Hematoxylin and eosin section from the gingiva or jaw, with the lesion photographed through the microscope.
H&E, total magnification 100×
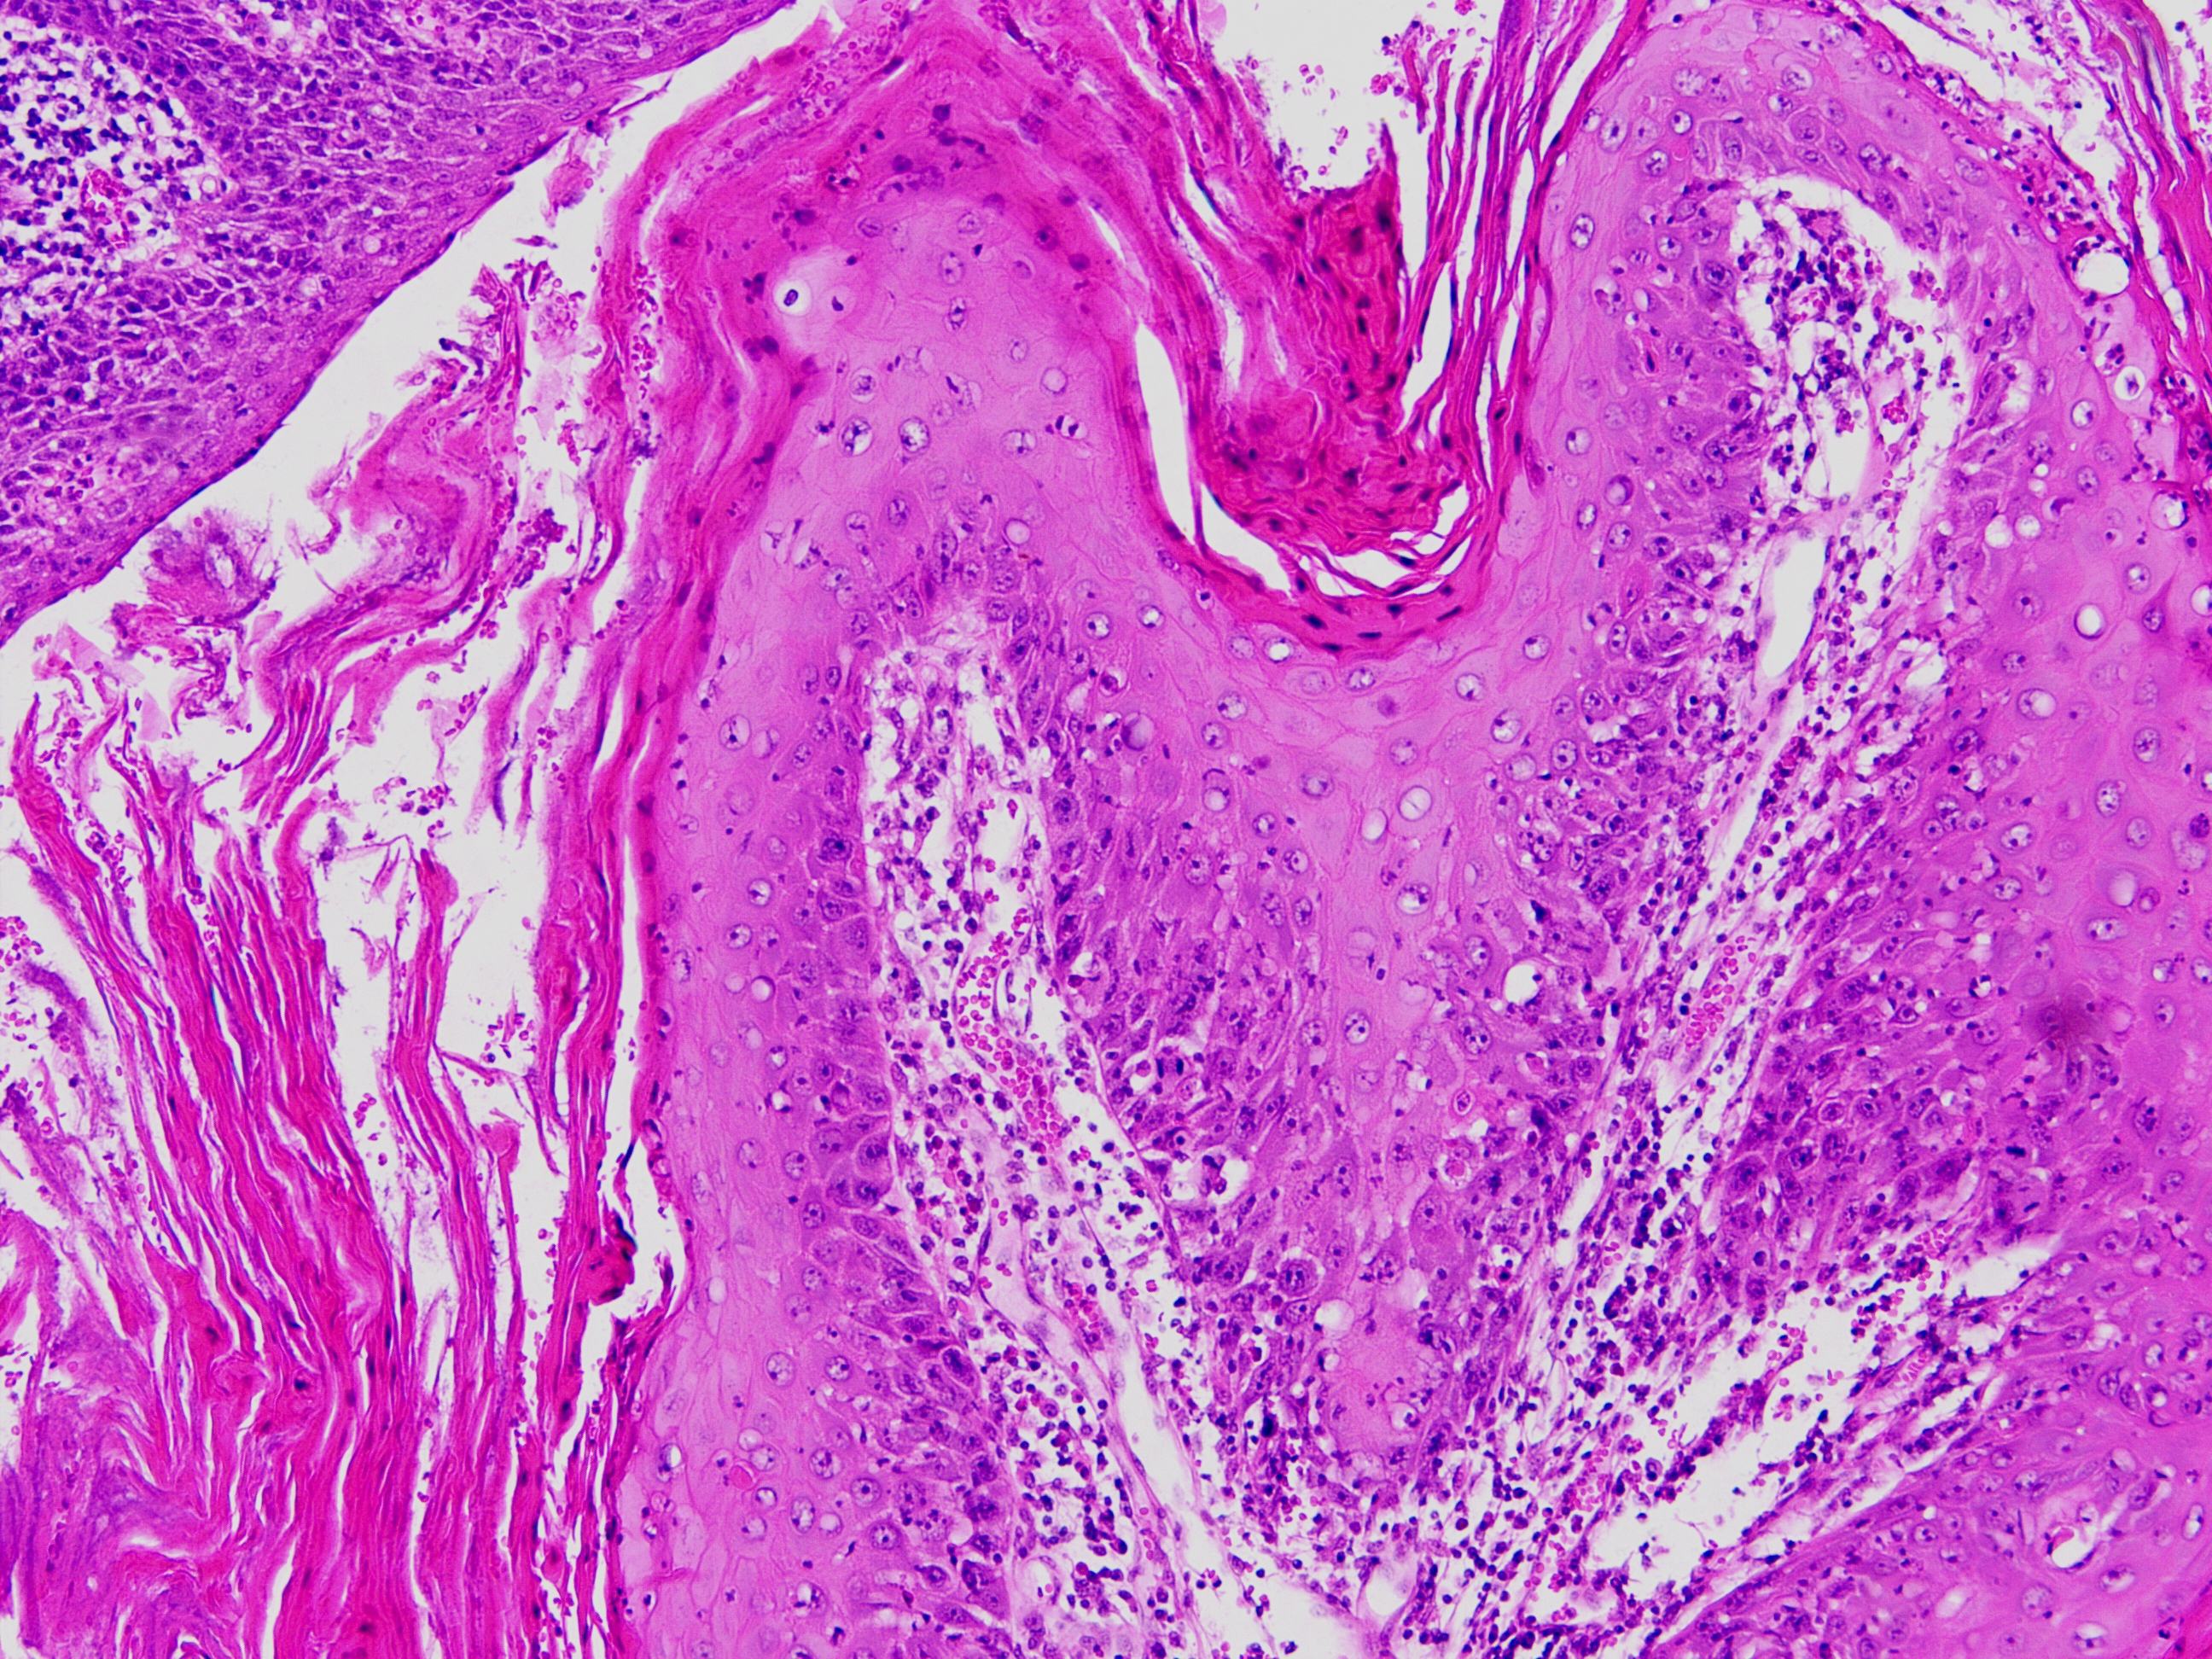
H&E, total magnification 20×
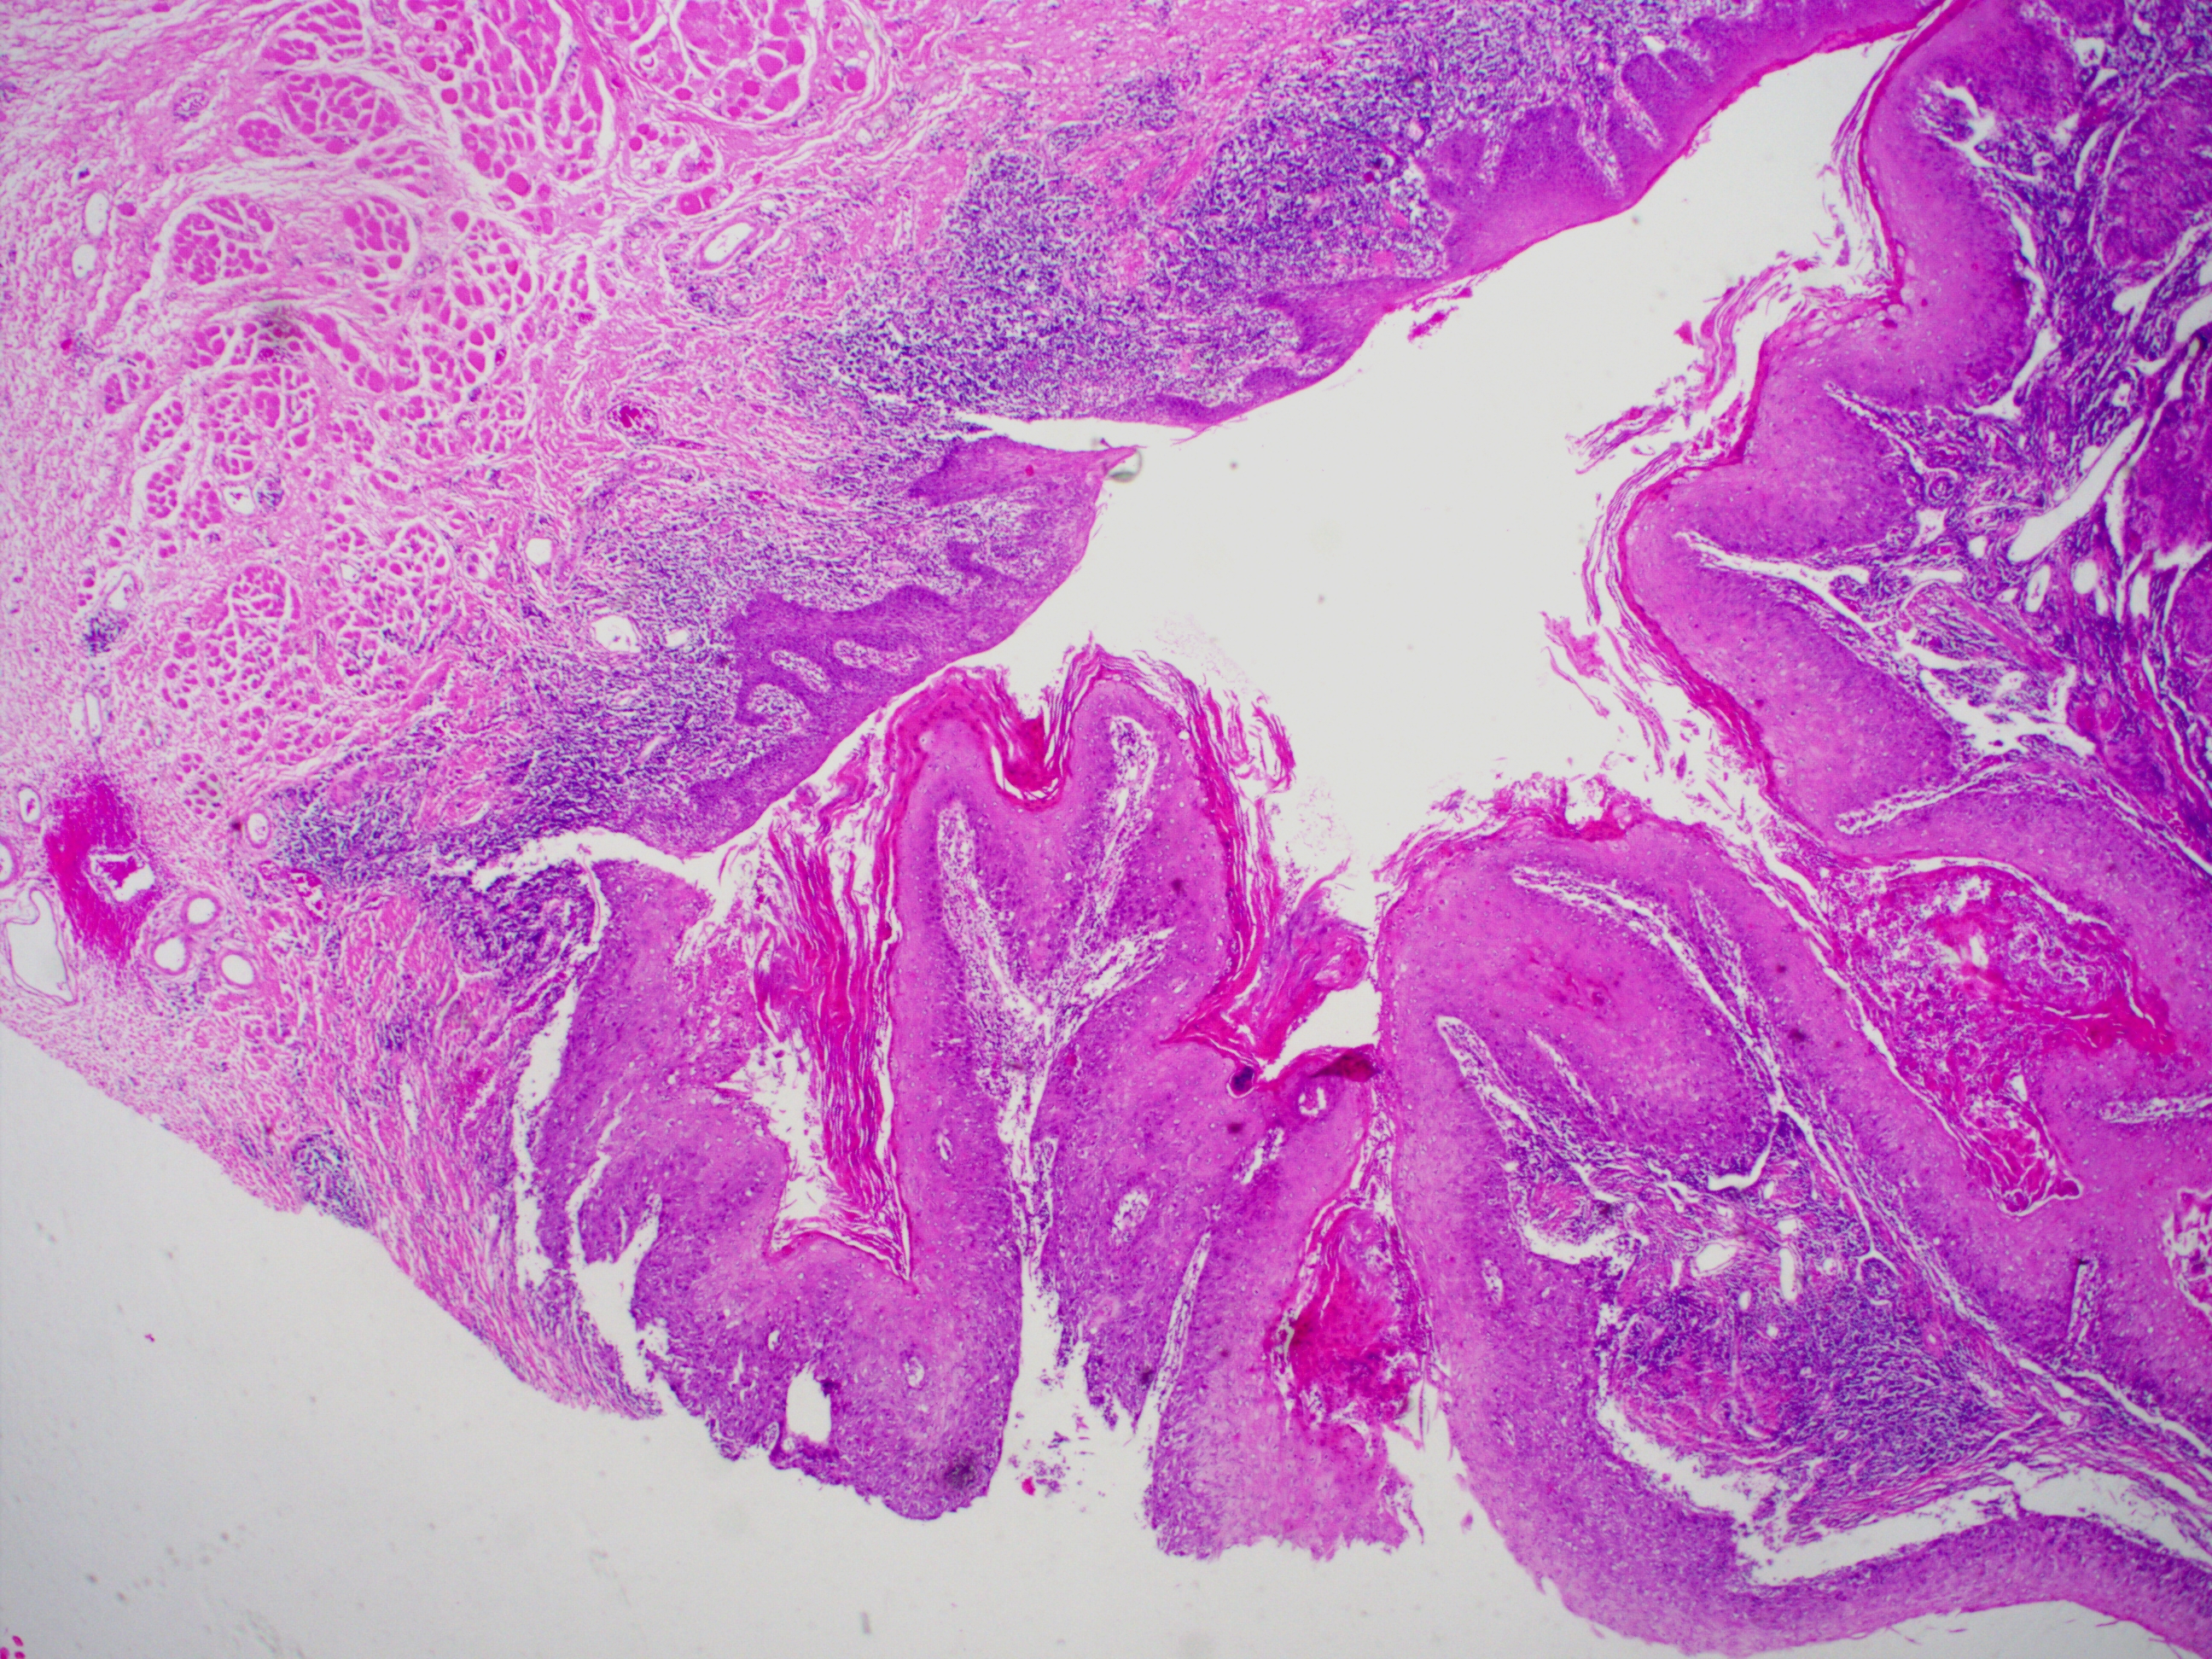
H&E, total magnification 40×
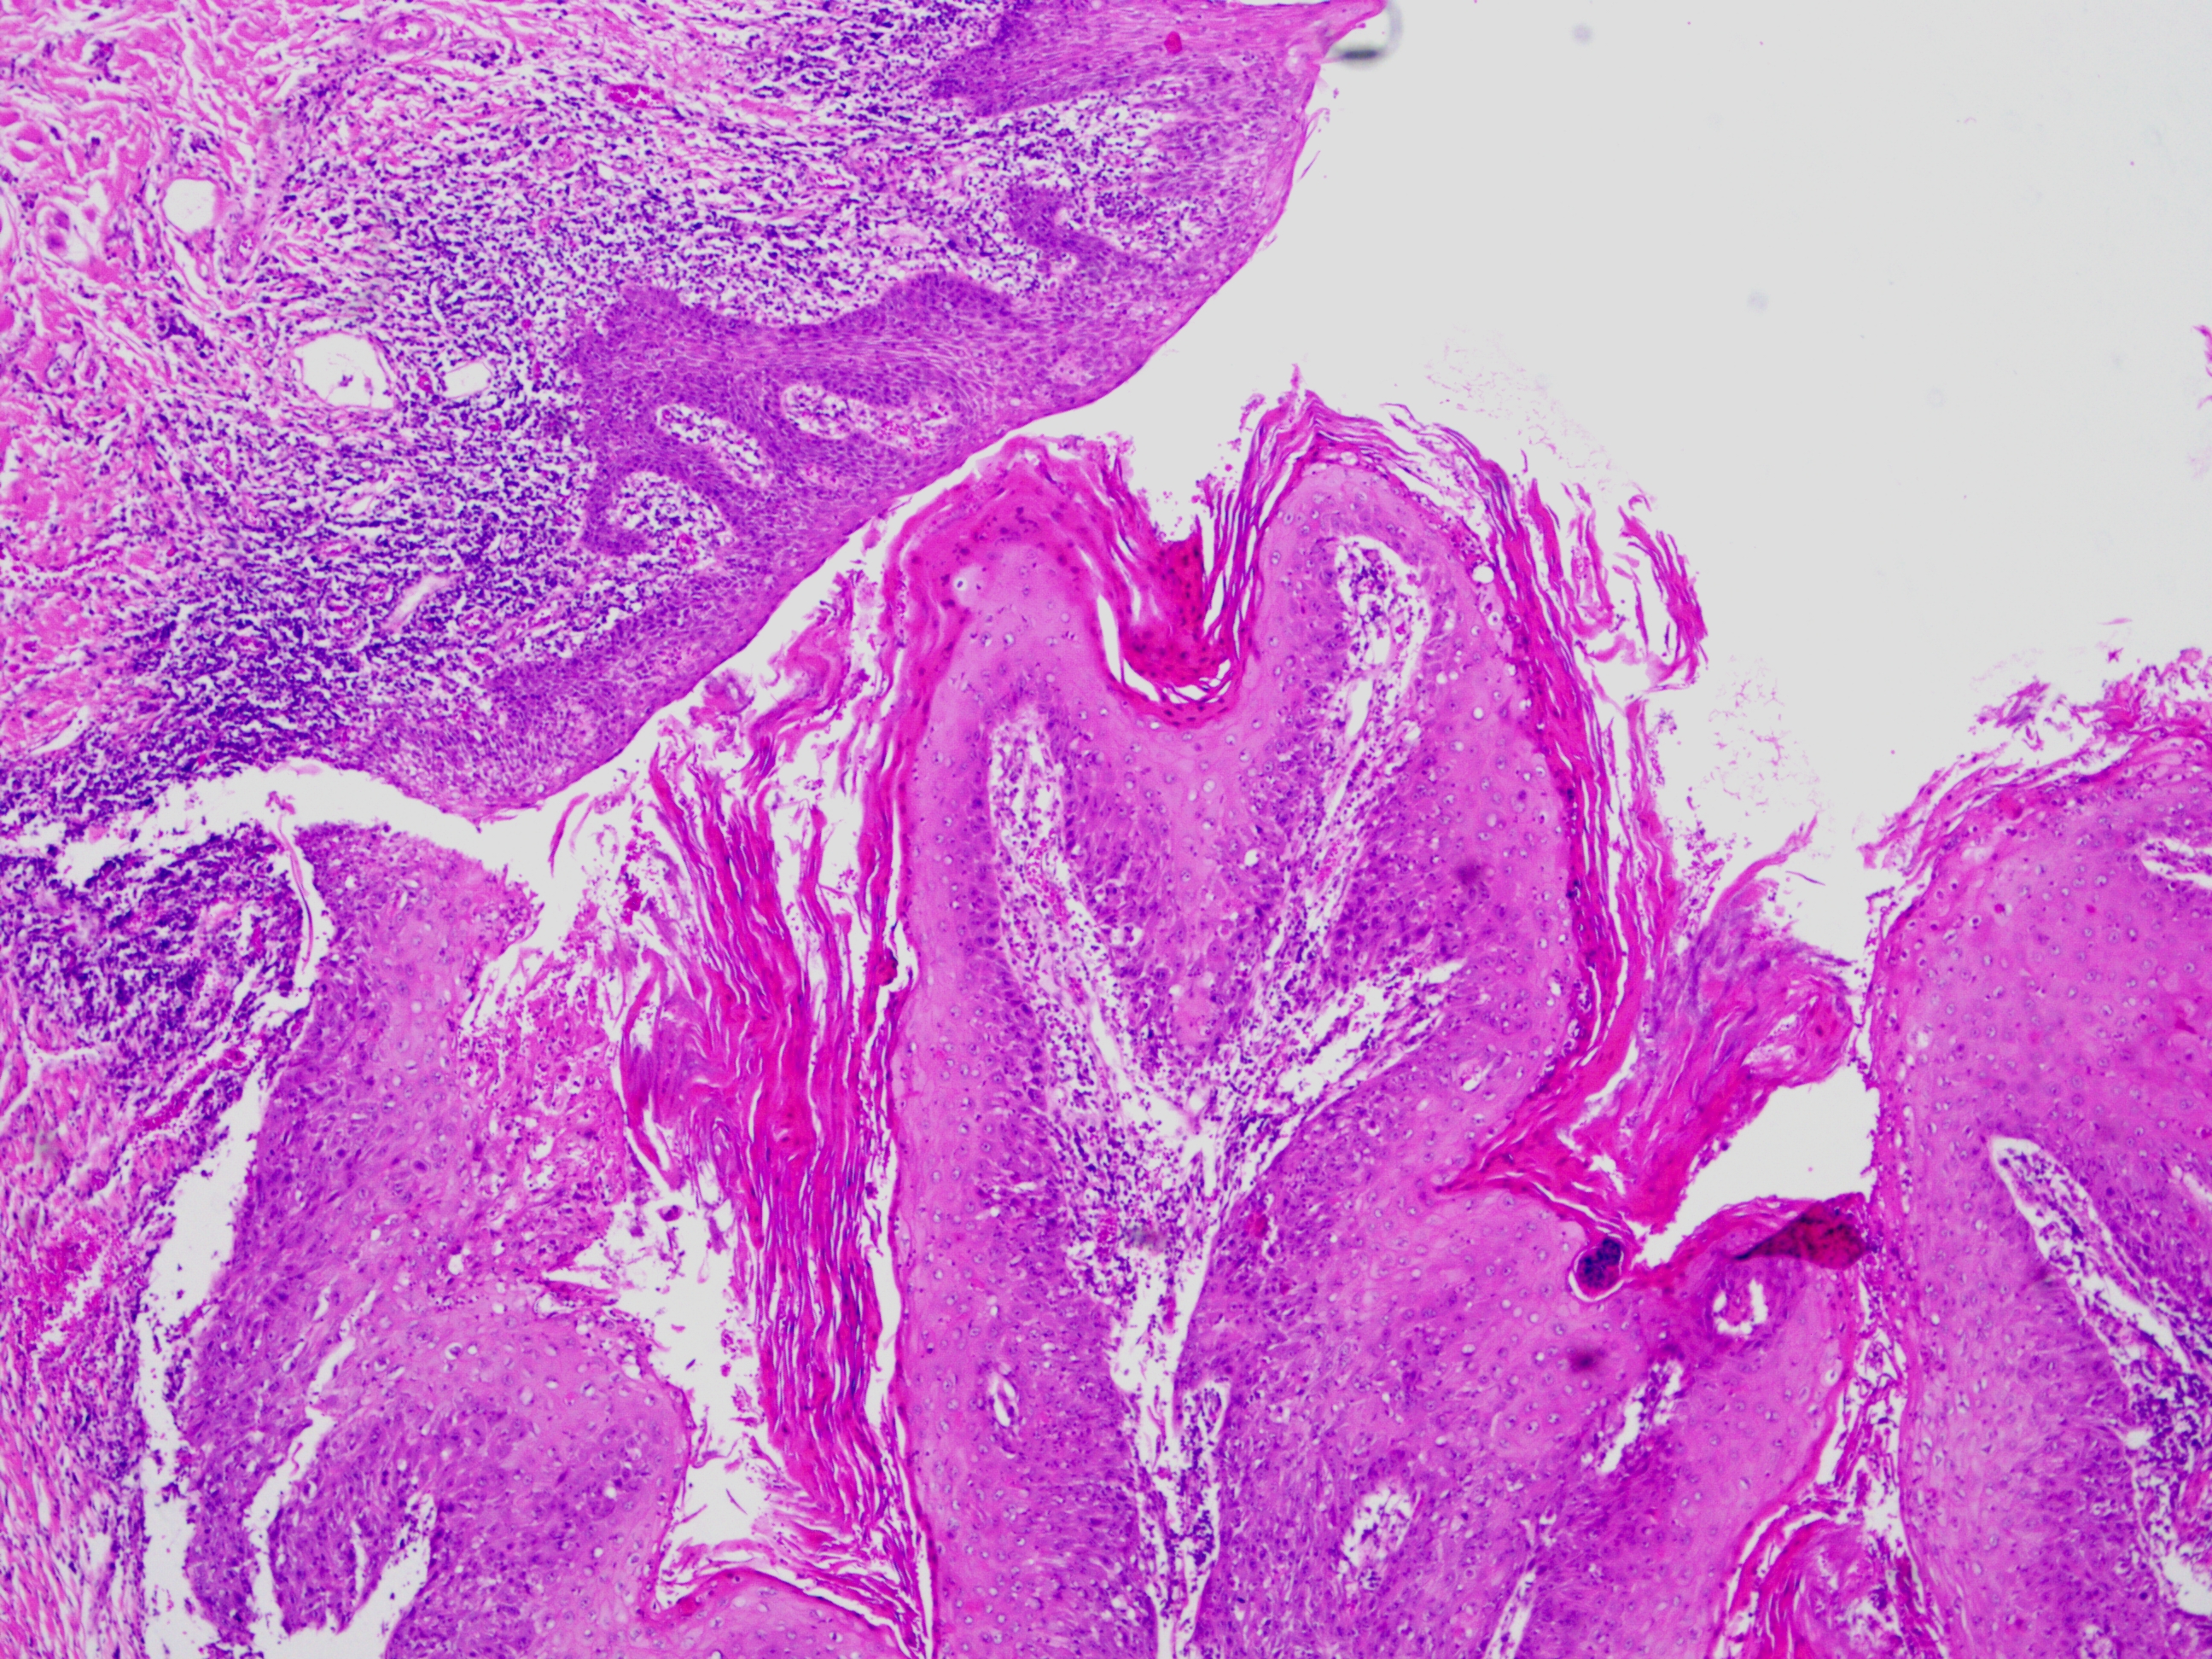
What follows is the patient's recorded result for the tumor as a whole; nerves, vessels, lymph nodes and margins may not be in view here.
Diagnosis: oral squamous cell carcinoma
Differentiation: well differentiated
Perineural invasion: noted
Vascular invasion: not noted
Metastasis to head and neck lymph nodes: not noted
Surgical margin: negative